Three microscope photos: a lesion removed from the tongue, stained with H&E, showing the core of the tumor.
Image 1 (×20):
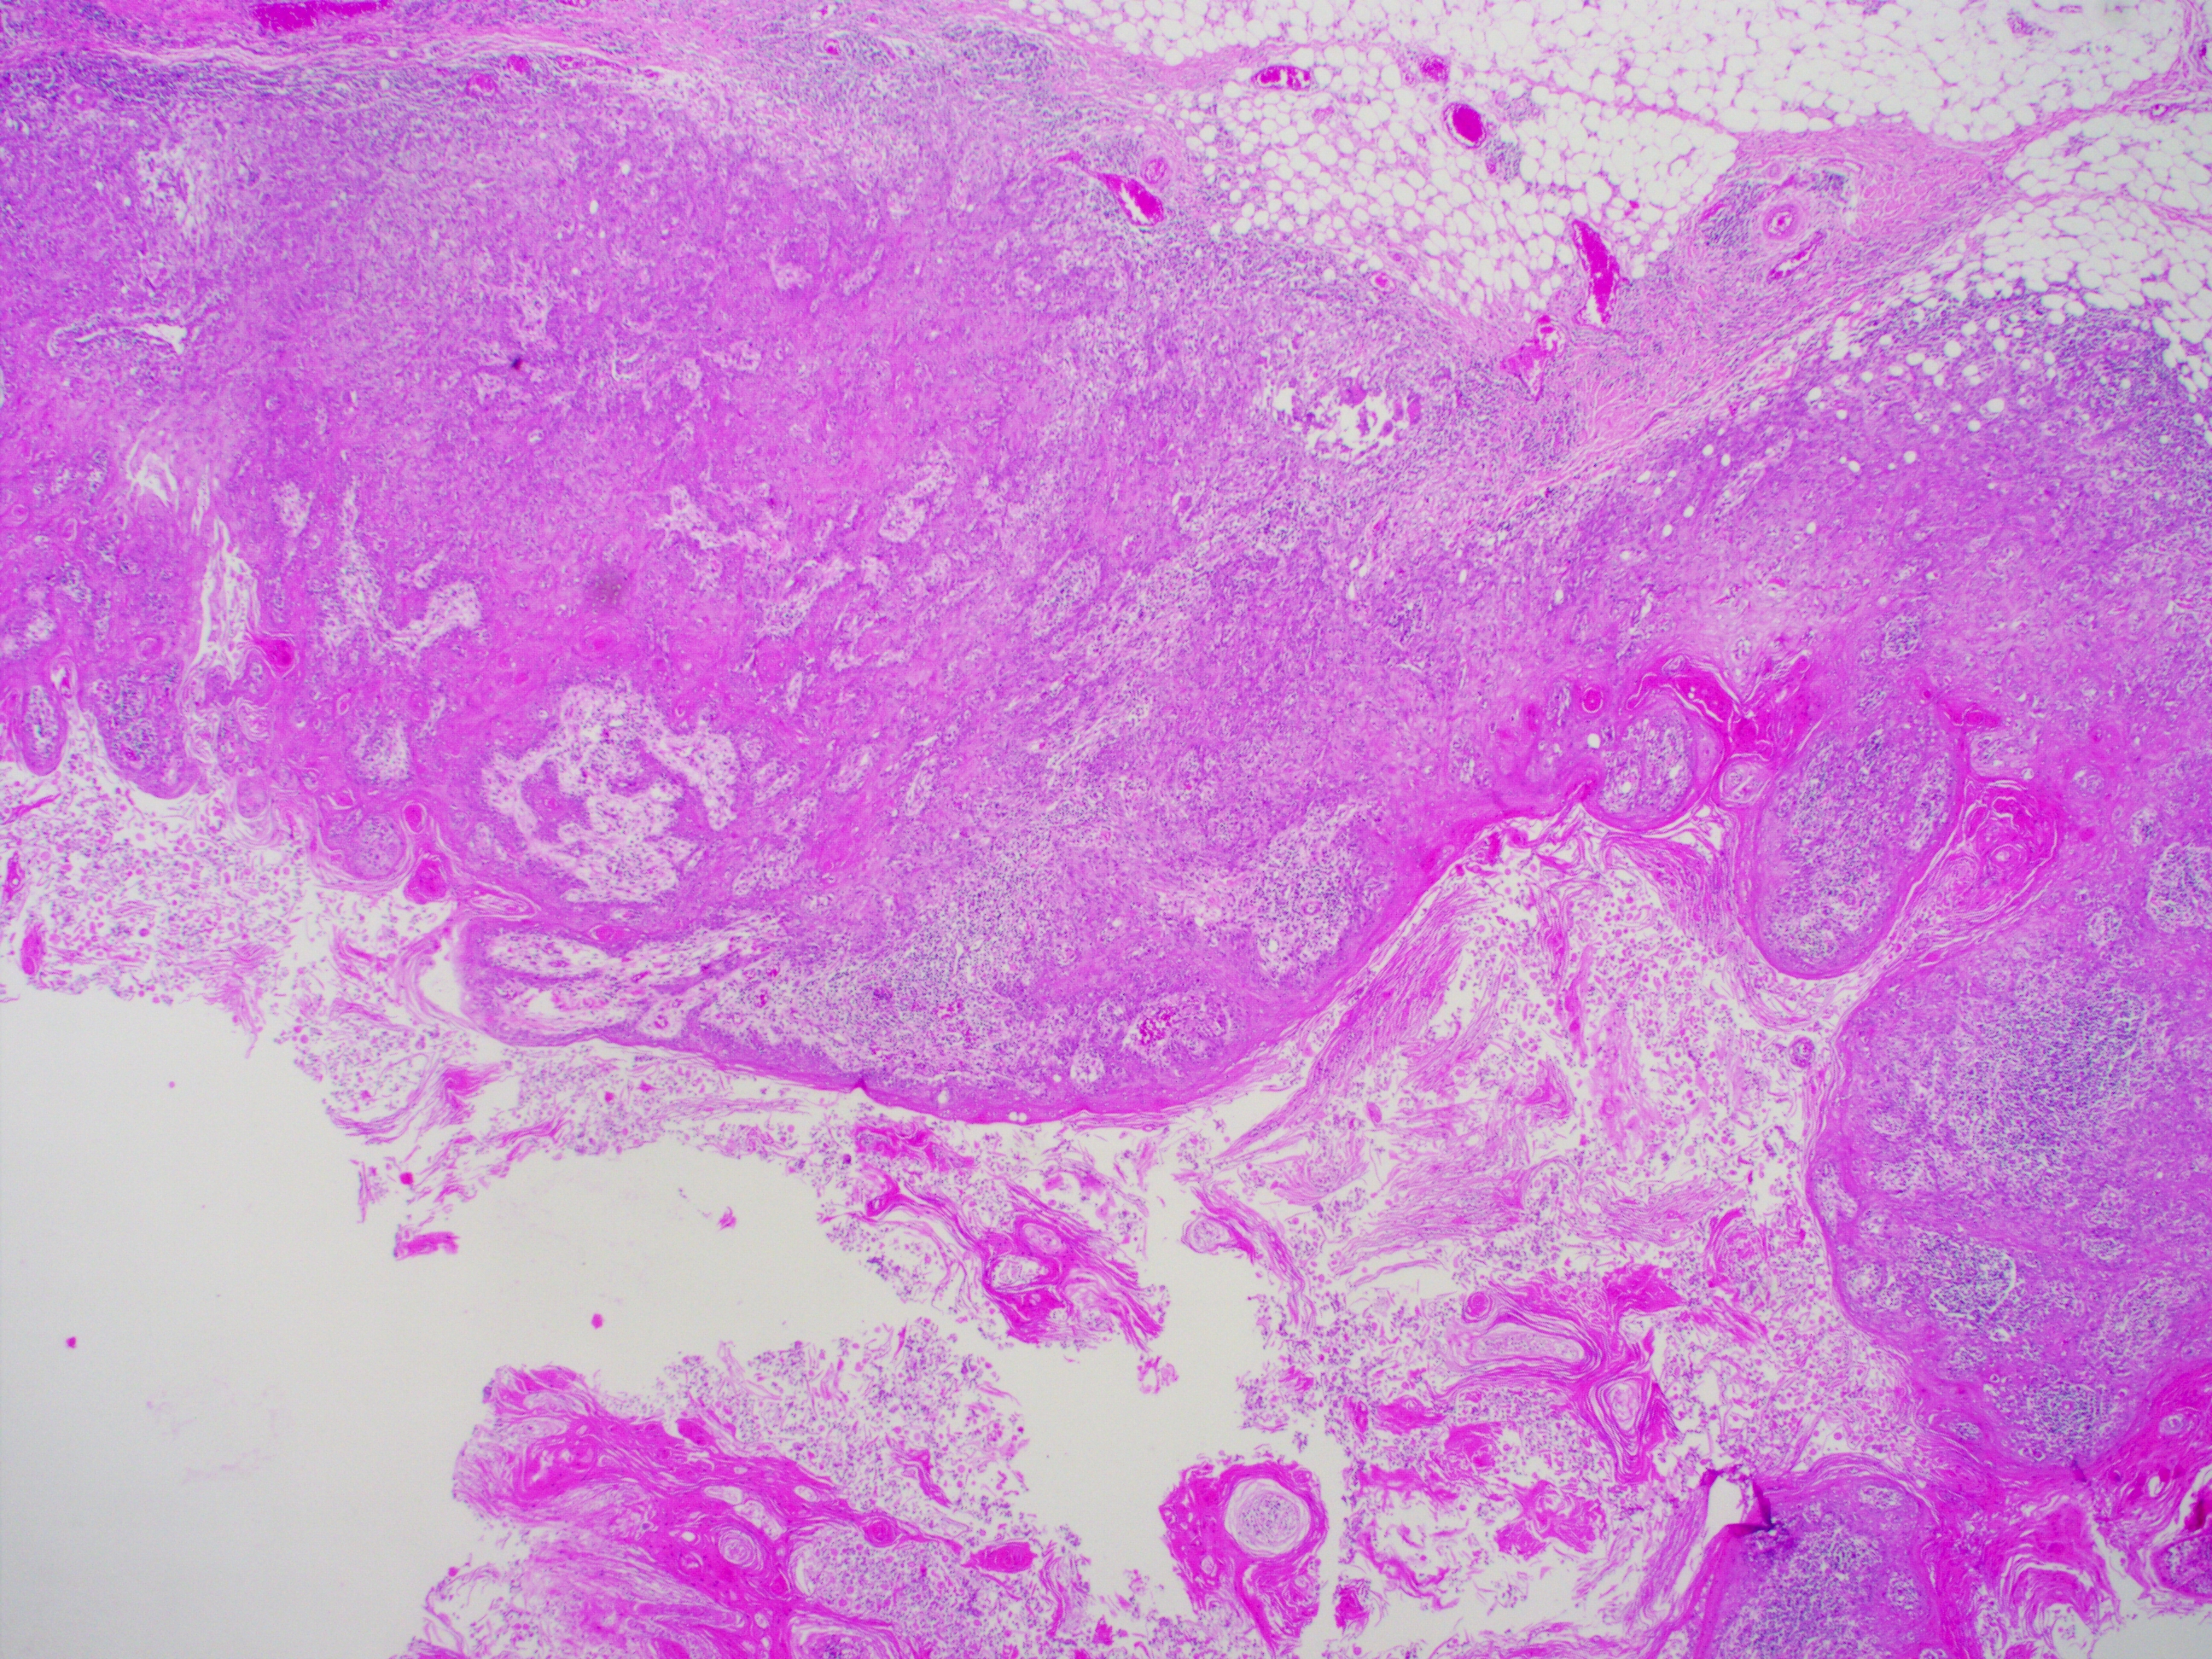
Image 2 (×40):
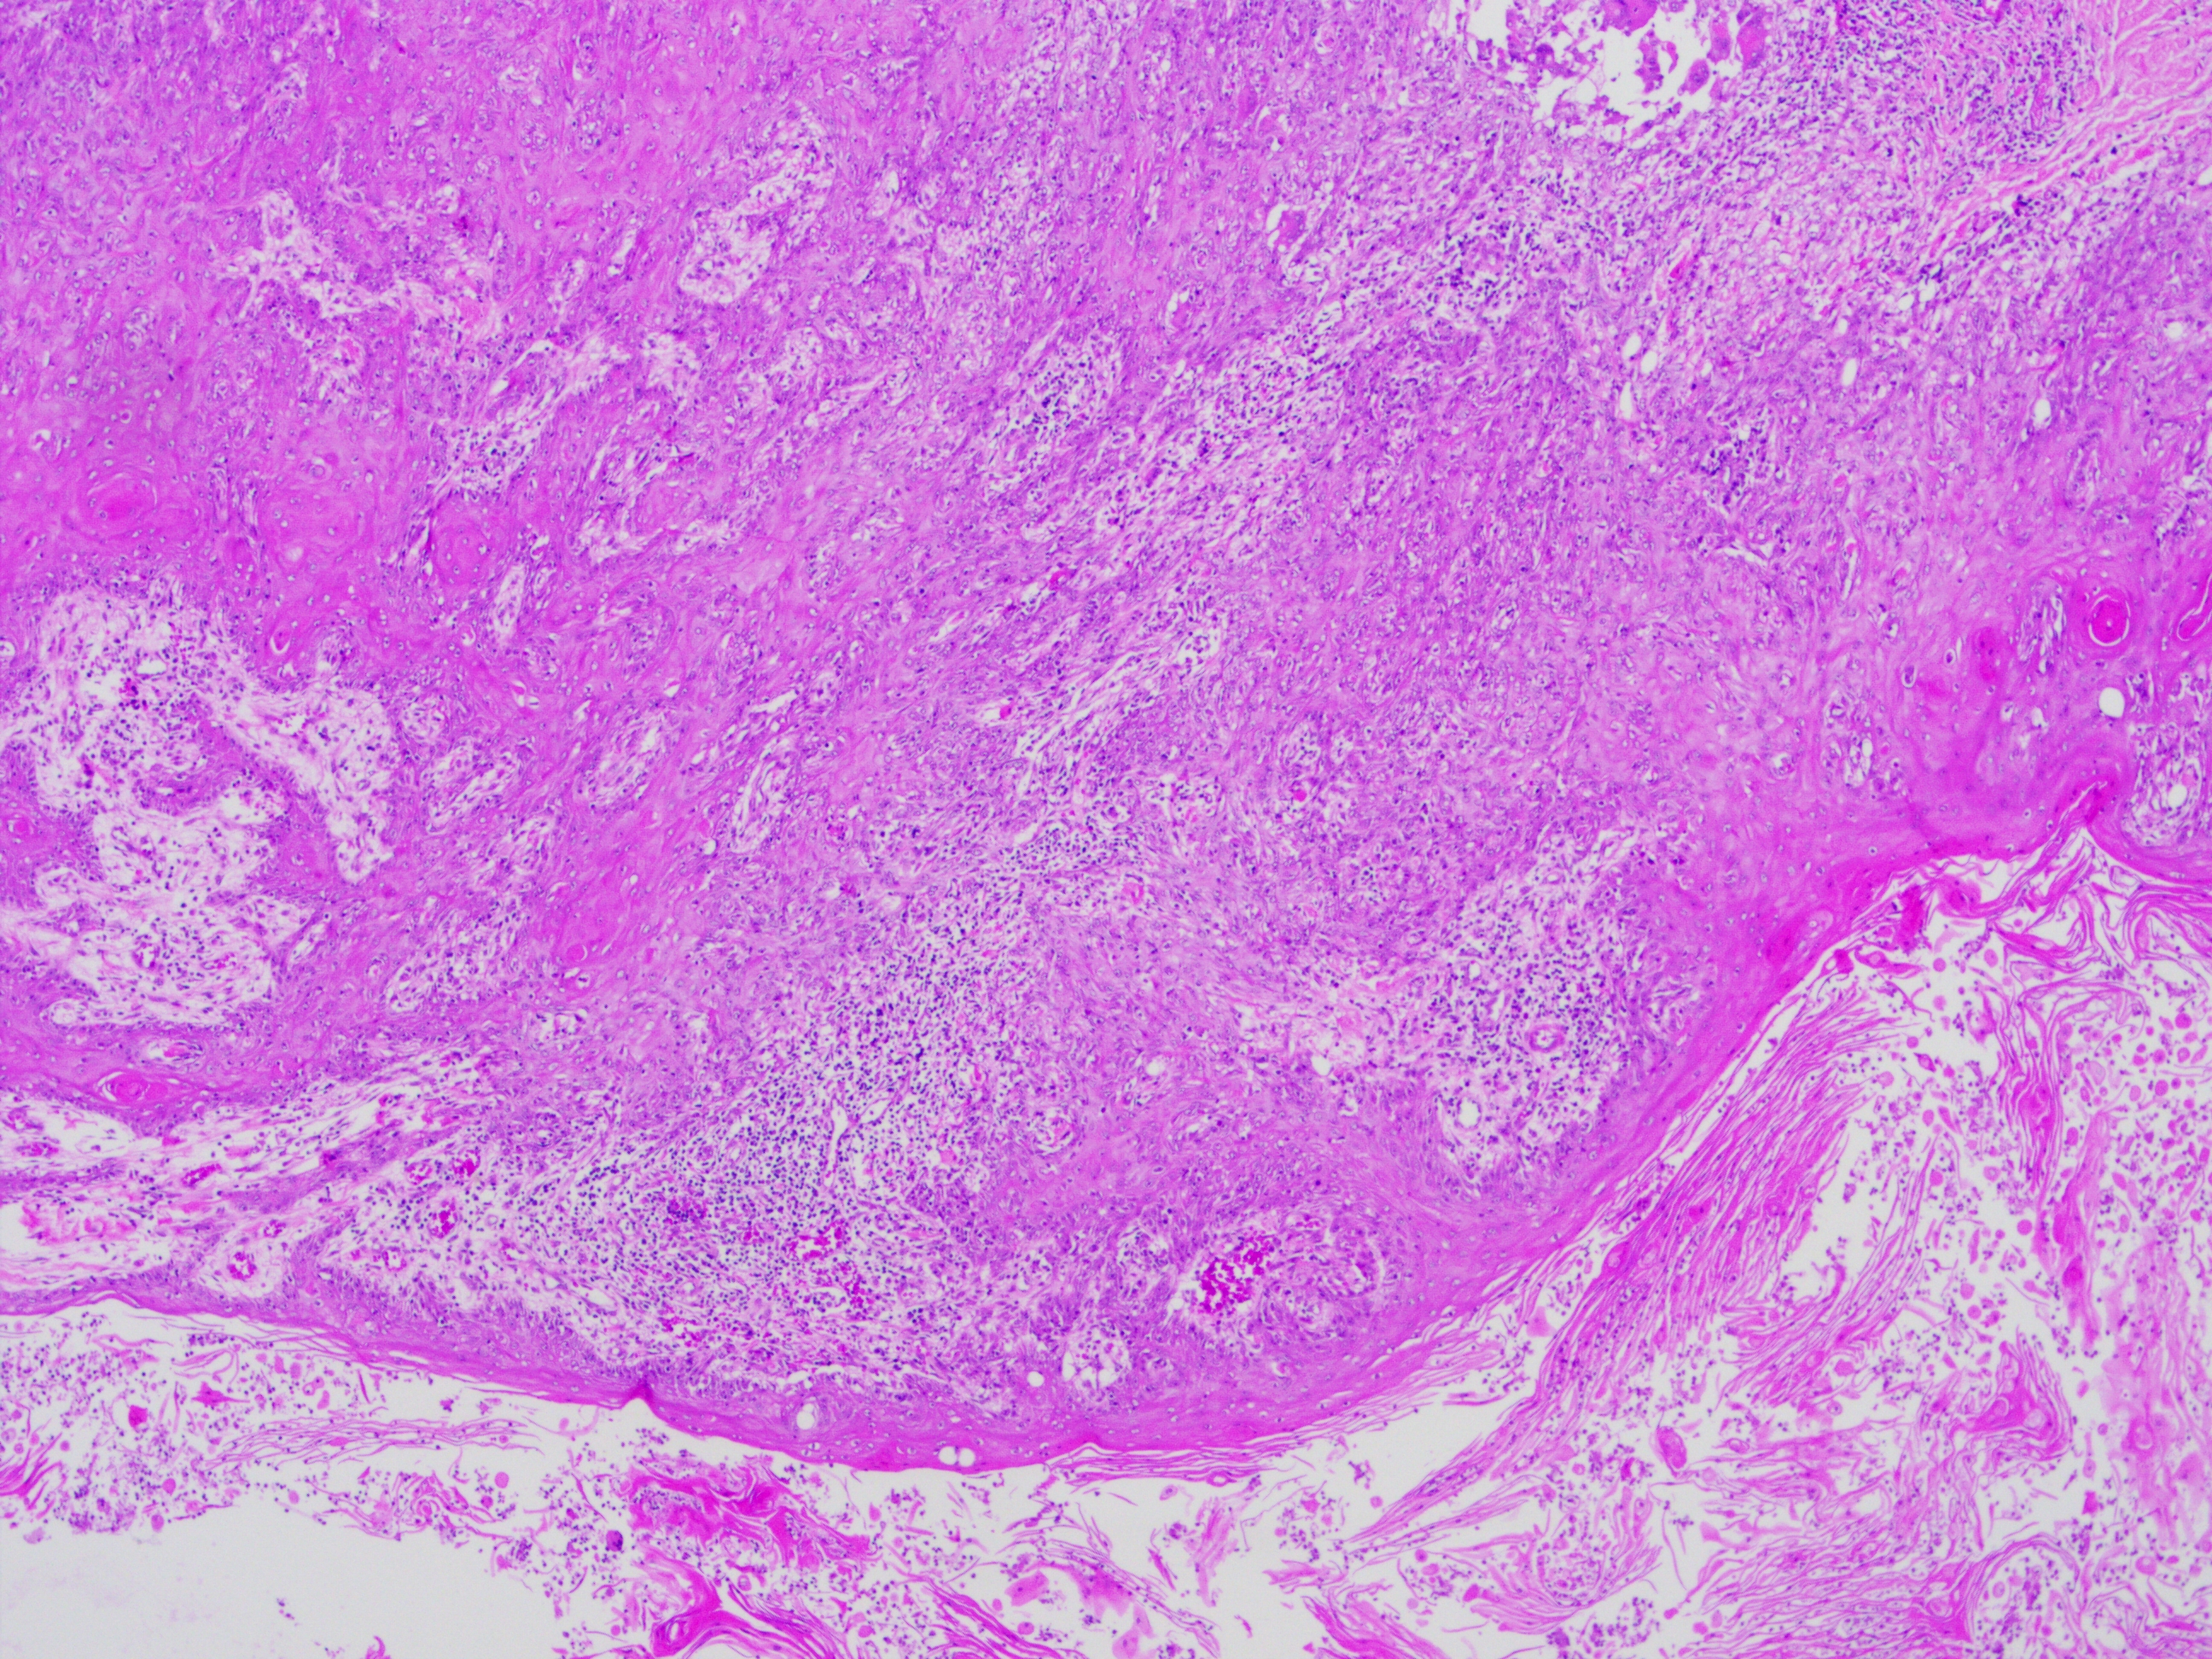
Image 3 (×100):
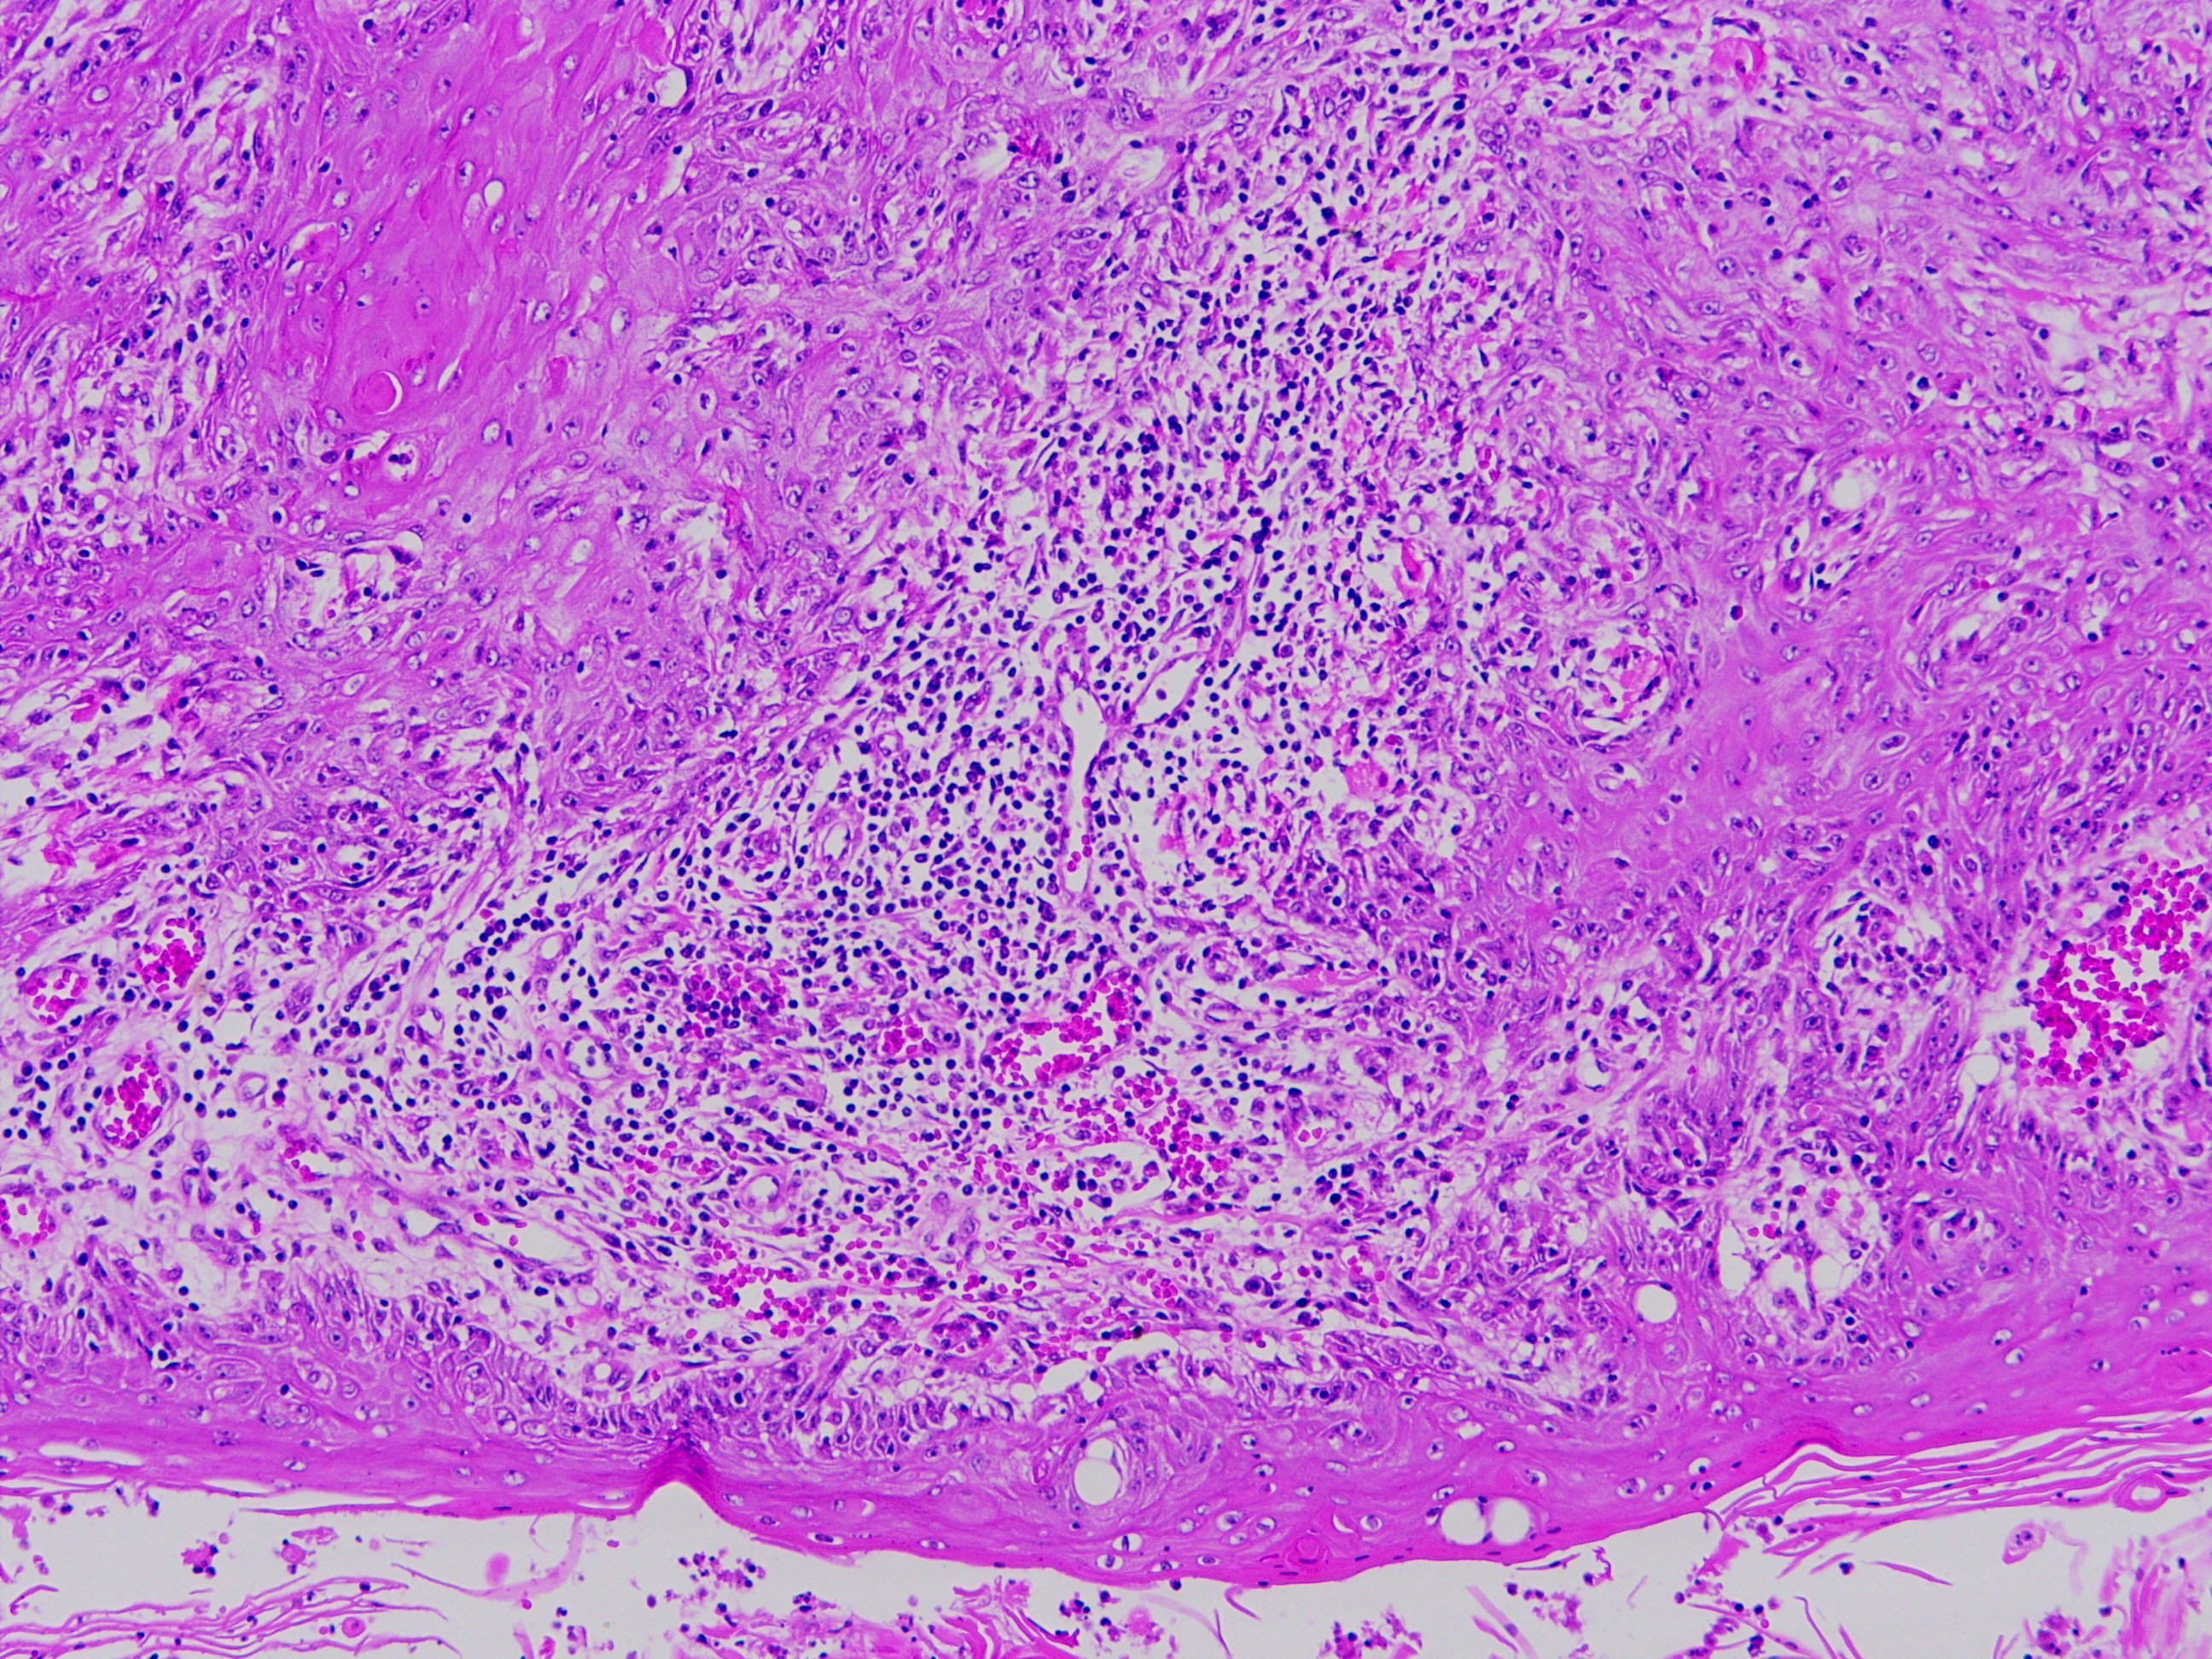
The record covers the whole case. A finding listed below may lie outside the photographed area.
Pathology gave a diagnosis of well differentiated squamous cell carcinoma of the tongue. The patient's record lists metastasis to head and neck lymph nodes. The record does not list perineural invasion or intravascular tumor emboli. The record gives the resection margin as clear of tumor.